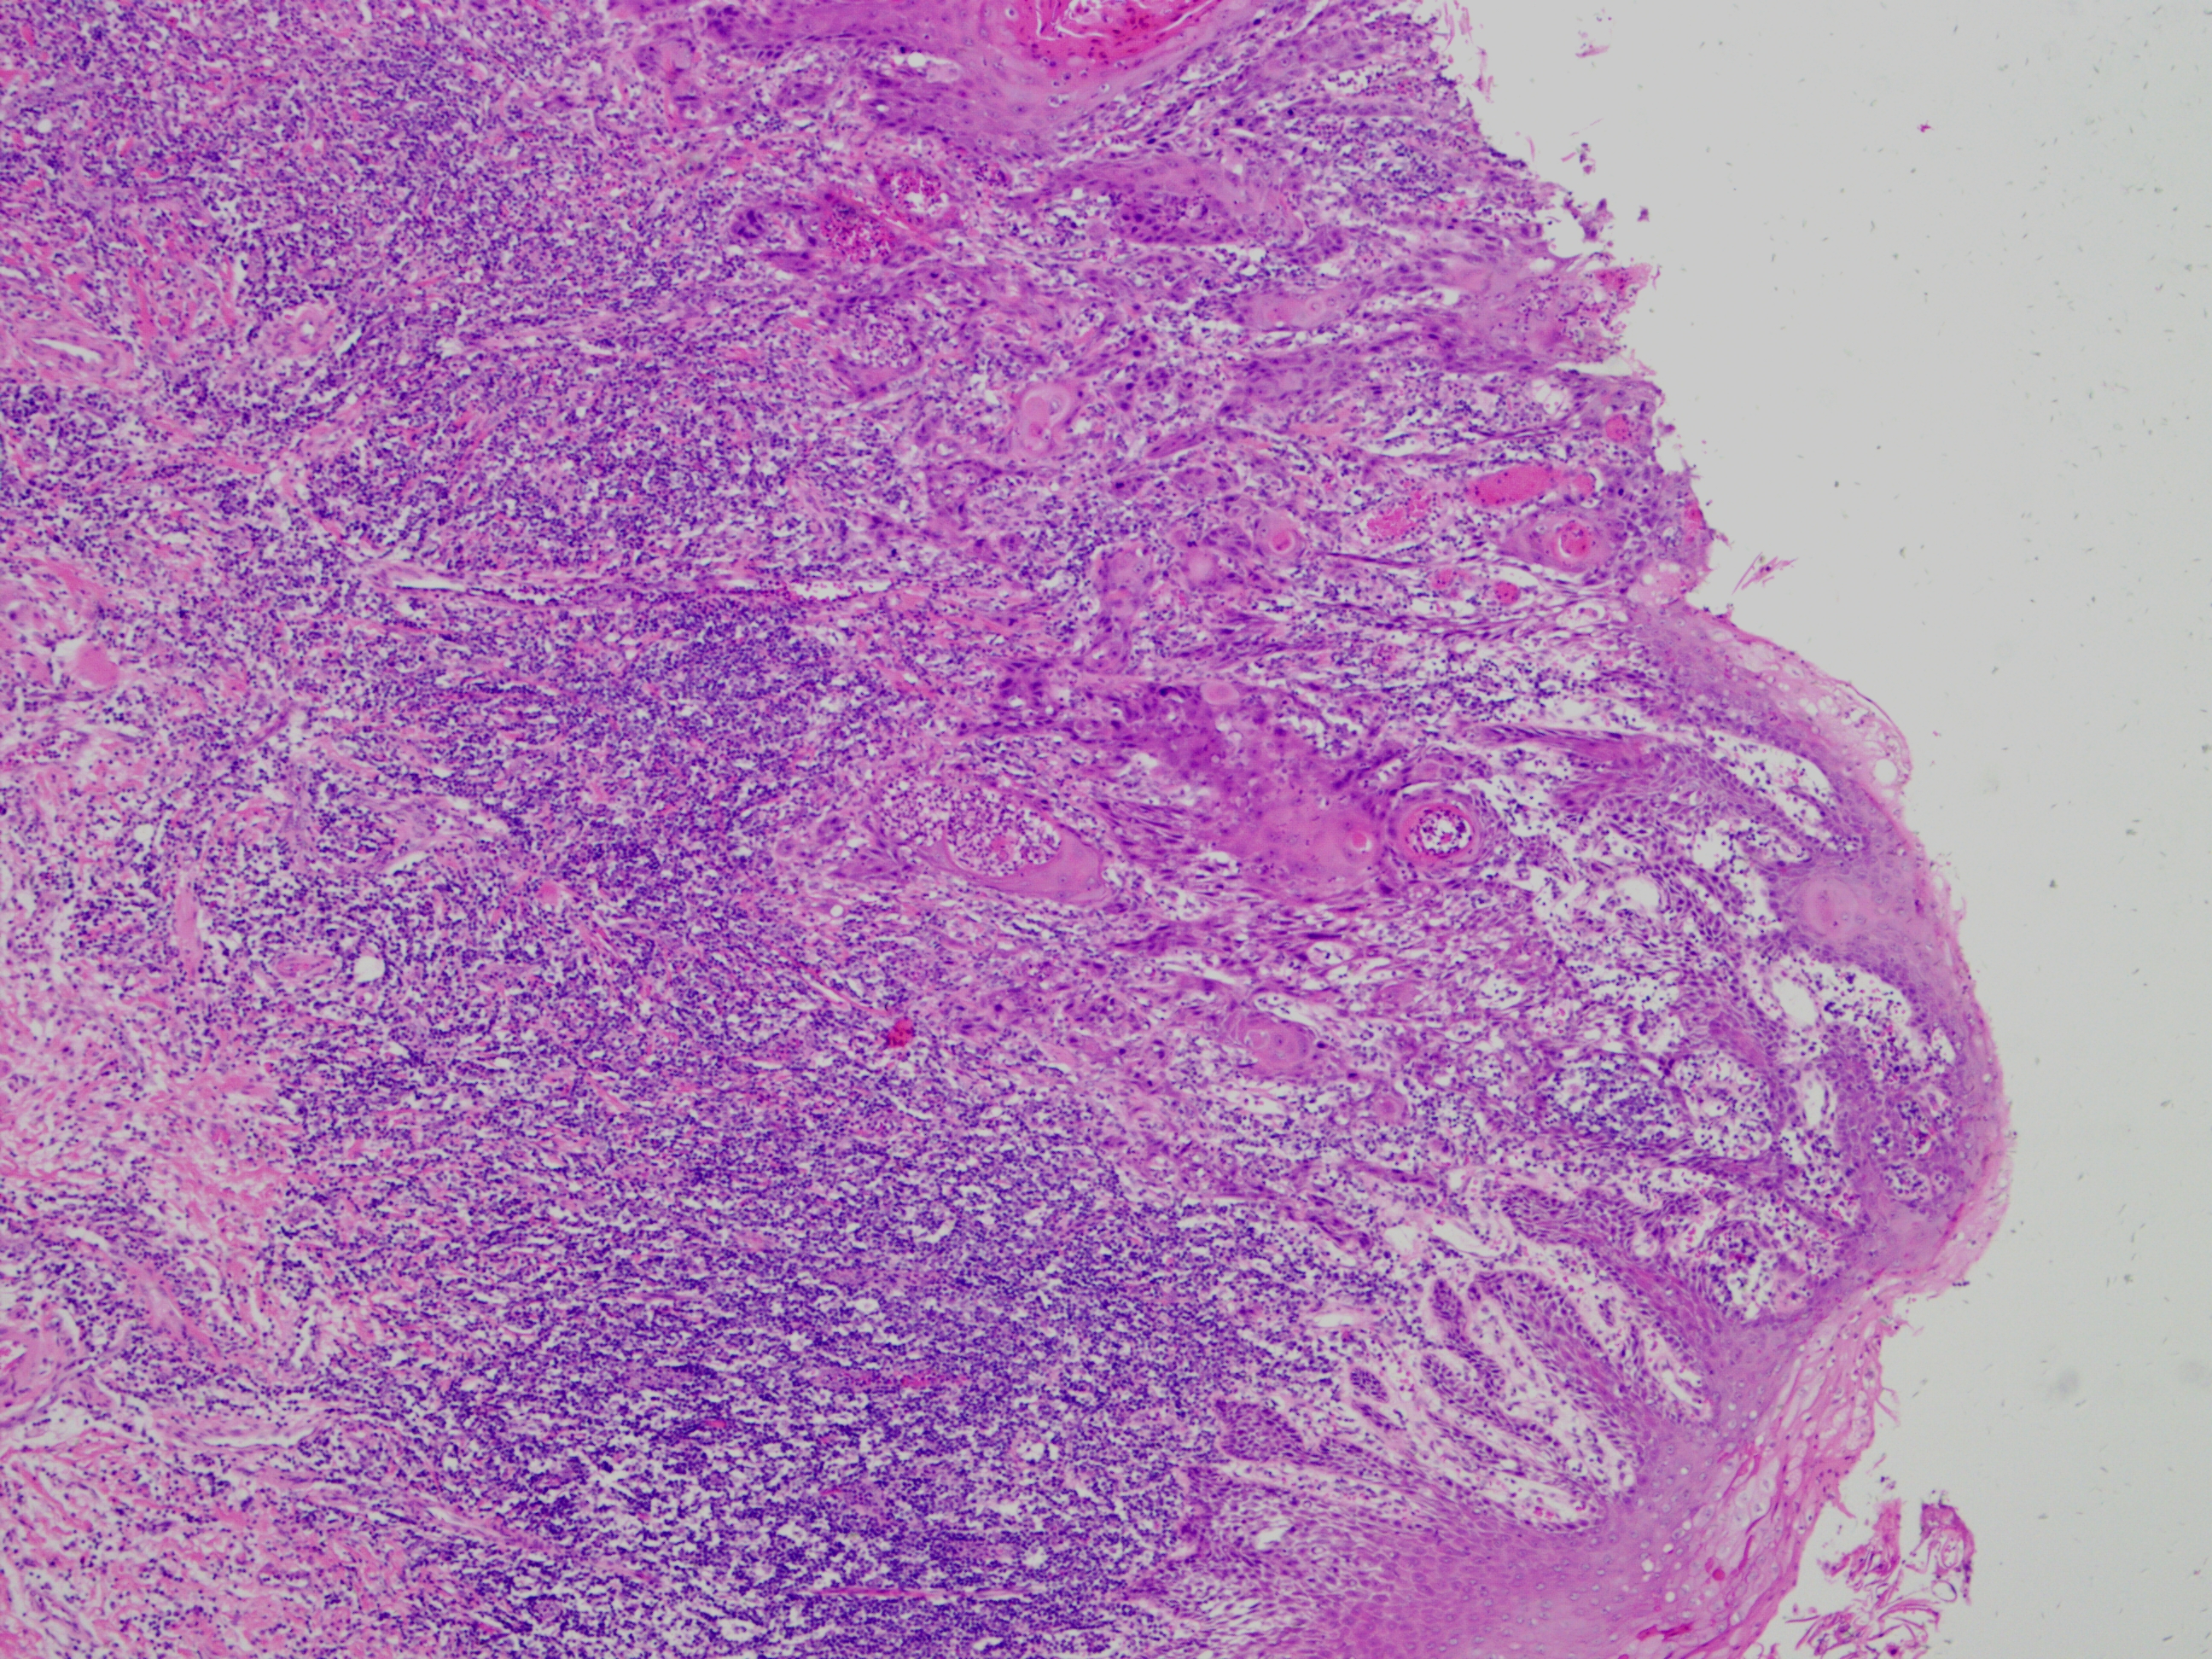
Figure 1. H&E, 4× objective.
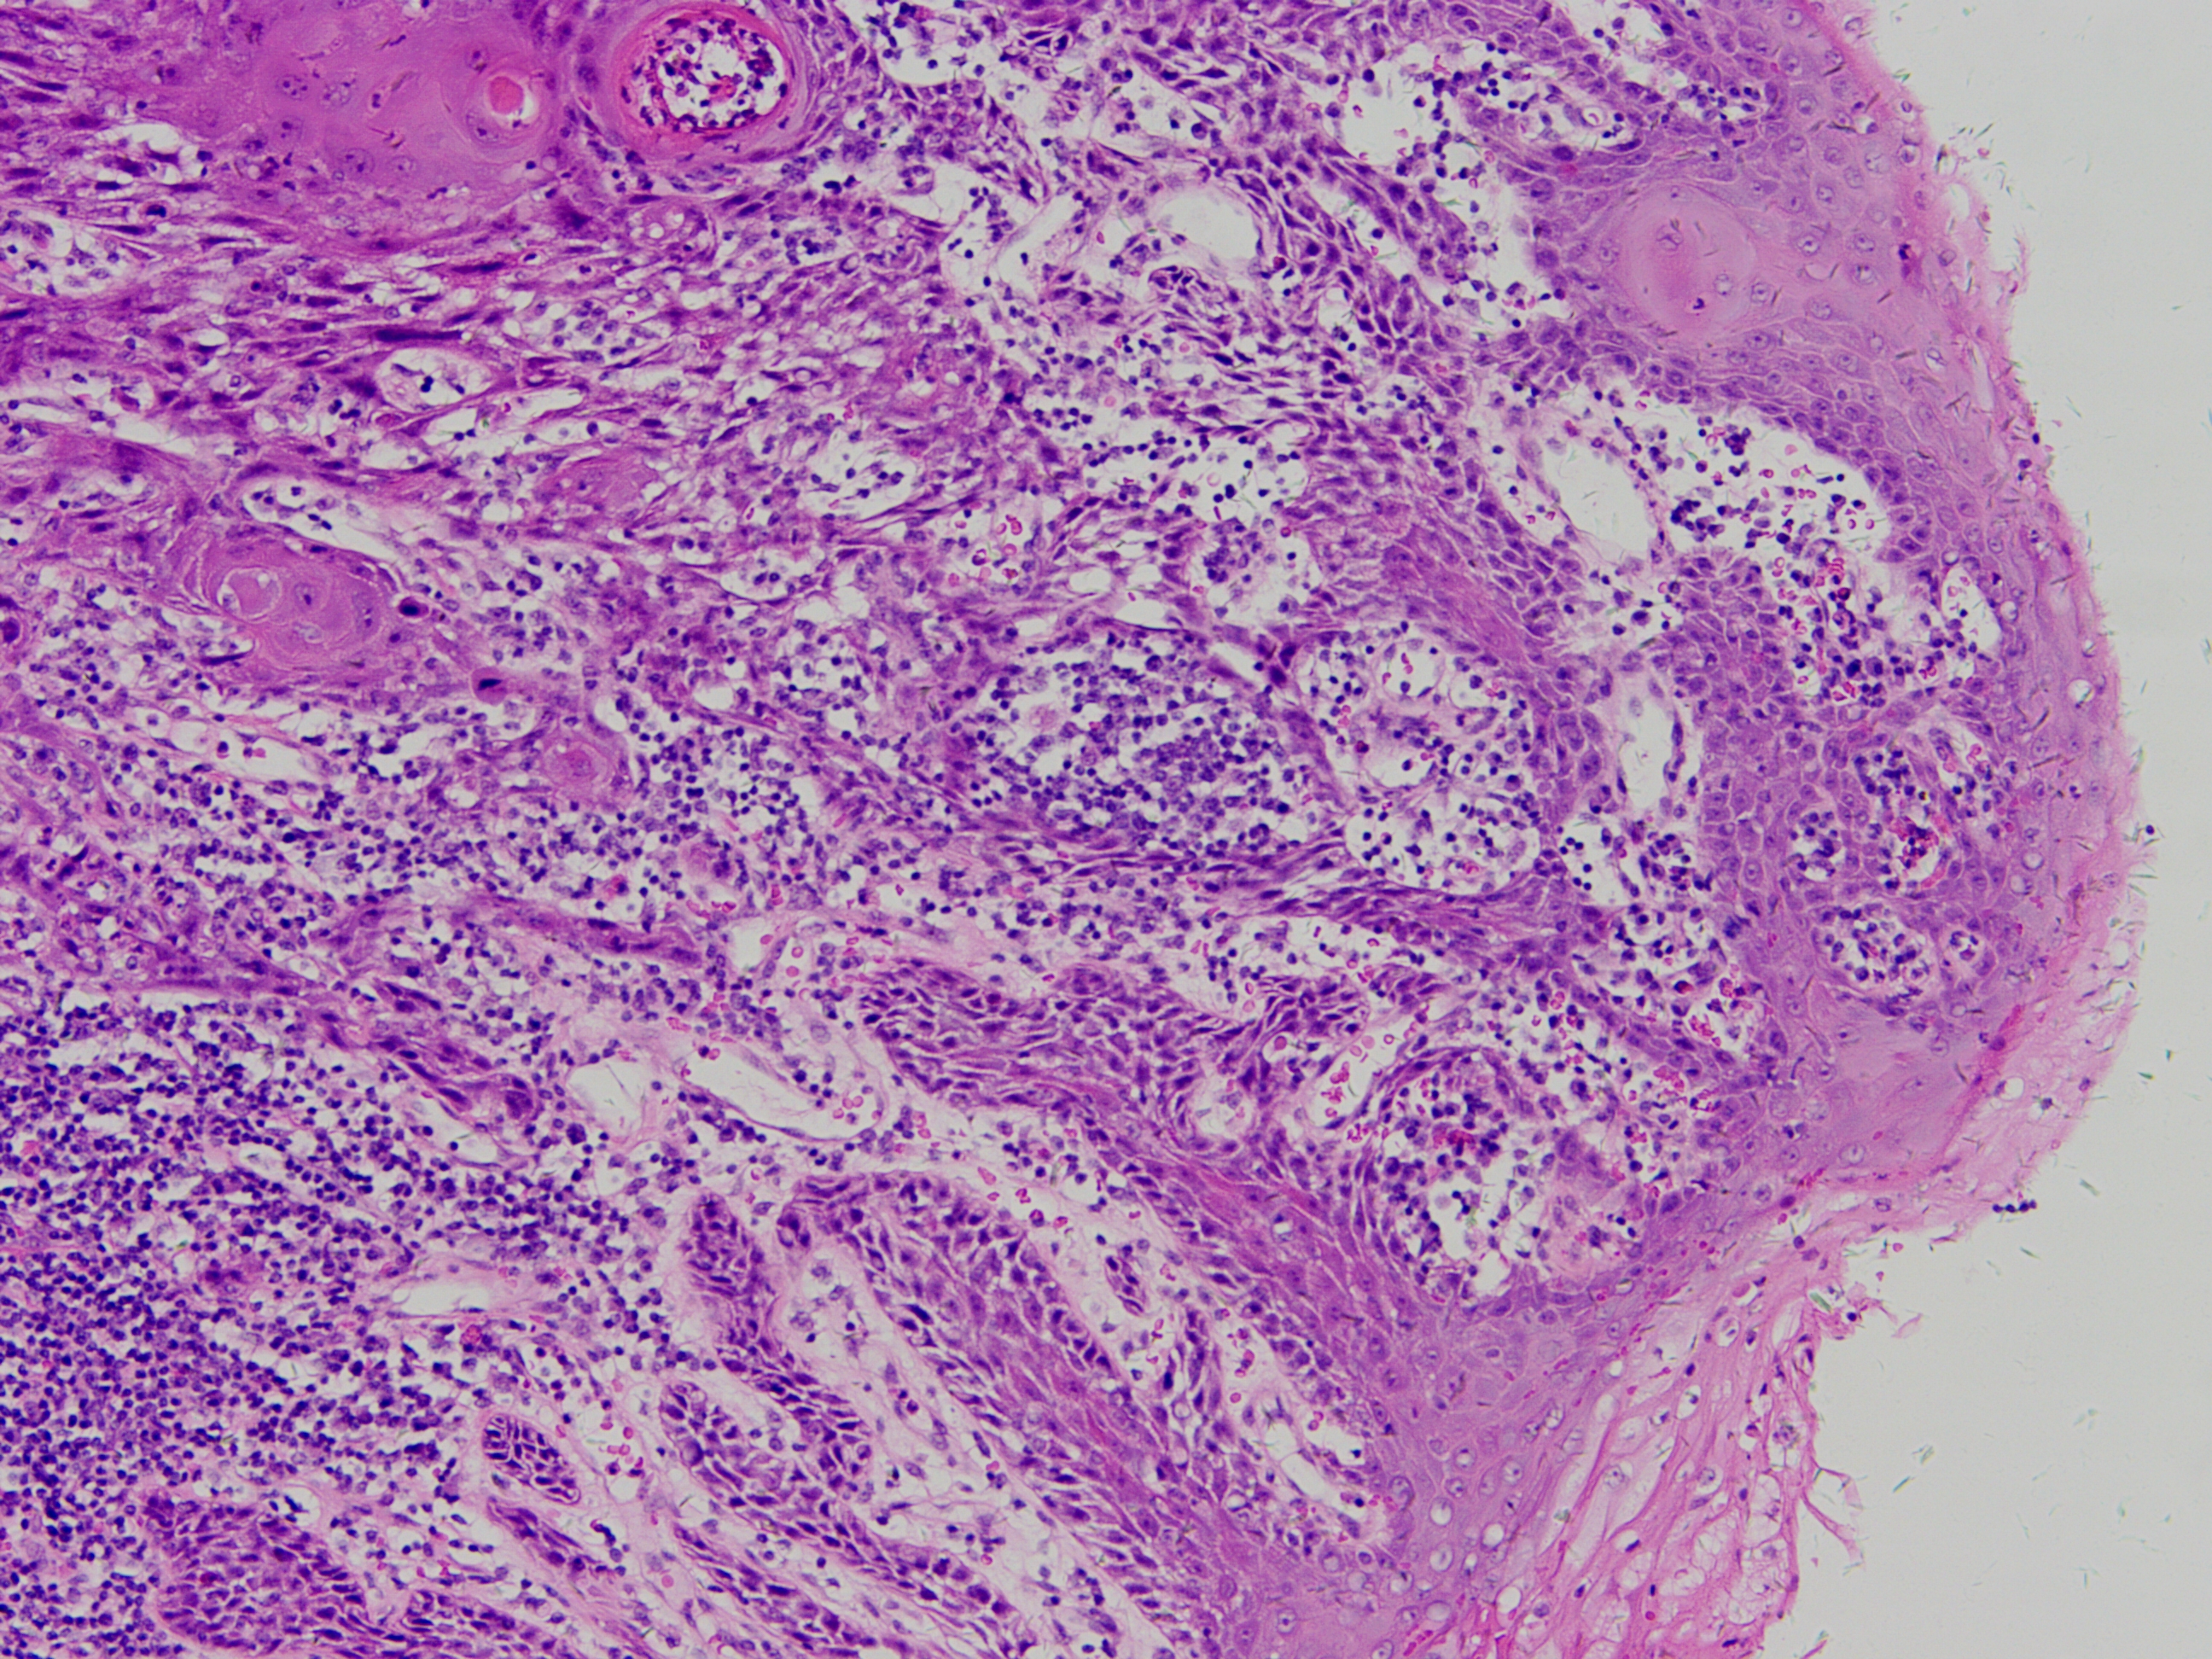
Figure 2. H&E, 10× objective.
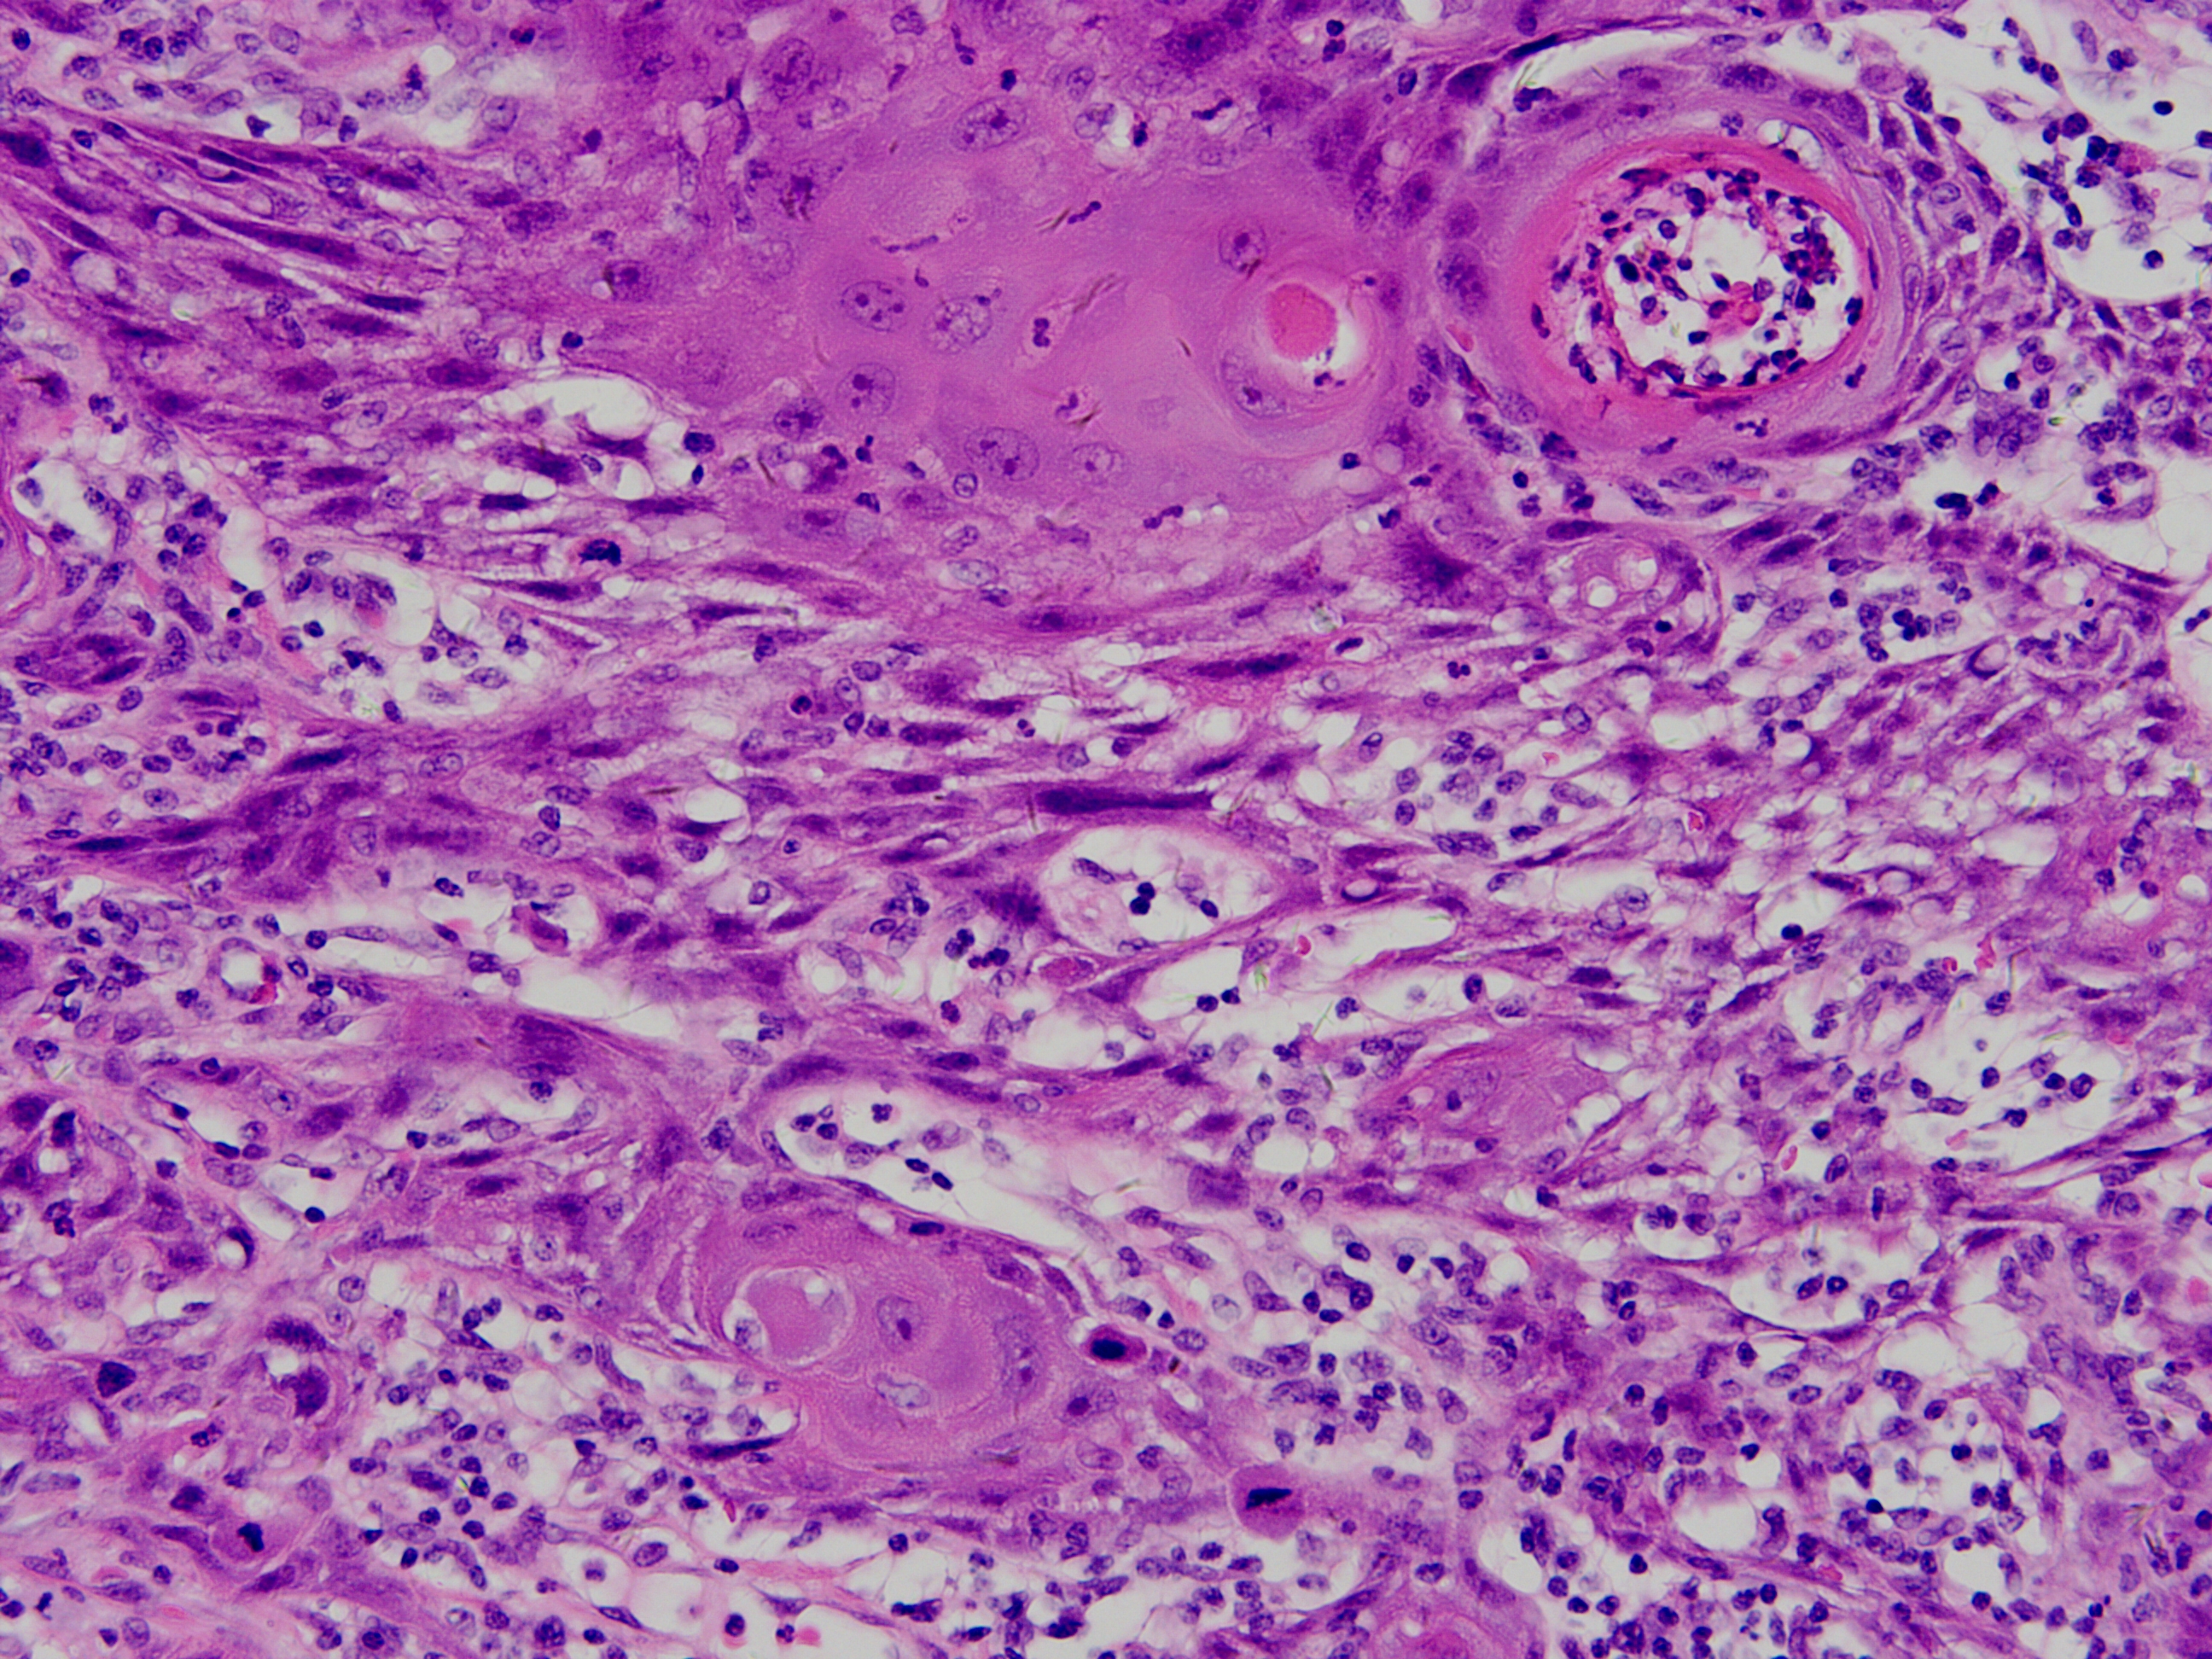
Figure 3. H&E, 20× objective.
H&E section from the gingiva or jaw showing the lesion.
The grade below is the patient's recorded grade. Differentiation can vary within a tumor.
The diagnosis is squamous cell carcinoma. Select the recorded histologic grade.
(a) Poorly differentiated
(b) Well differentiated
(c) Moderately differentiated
Moderately differentiated (option c).